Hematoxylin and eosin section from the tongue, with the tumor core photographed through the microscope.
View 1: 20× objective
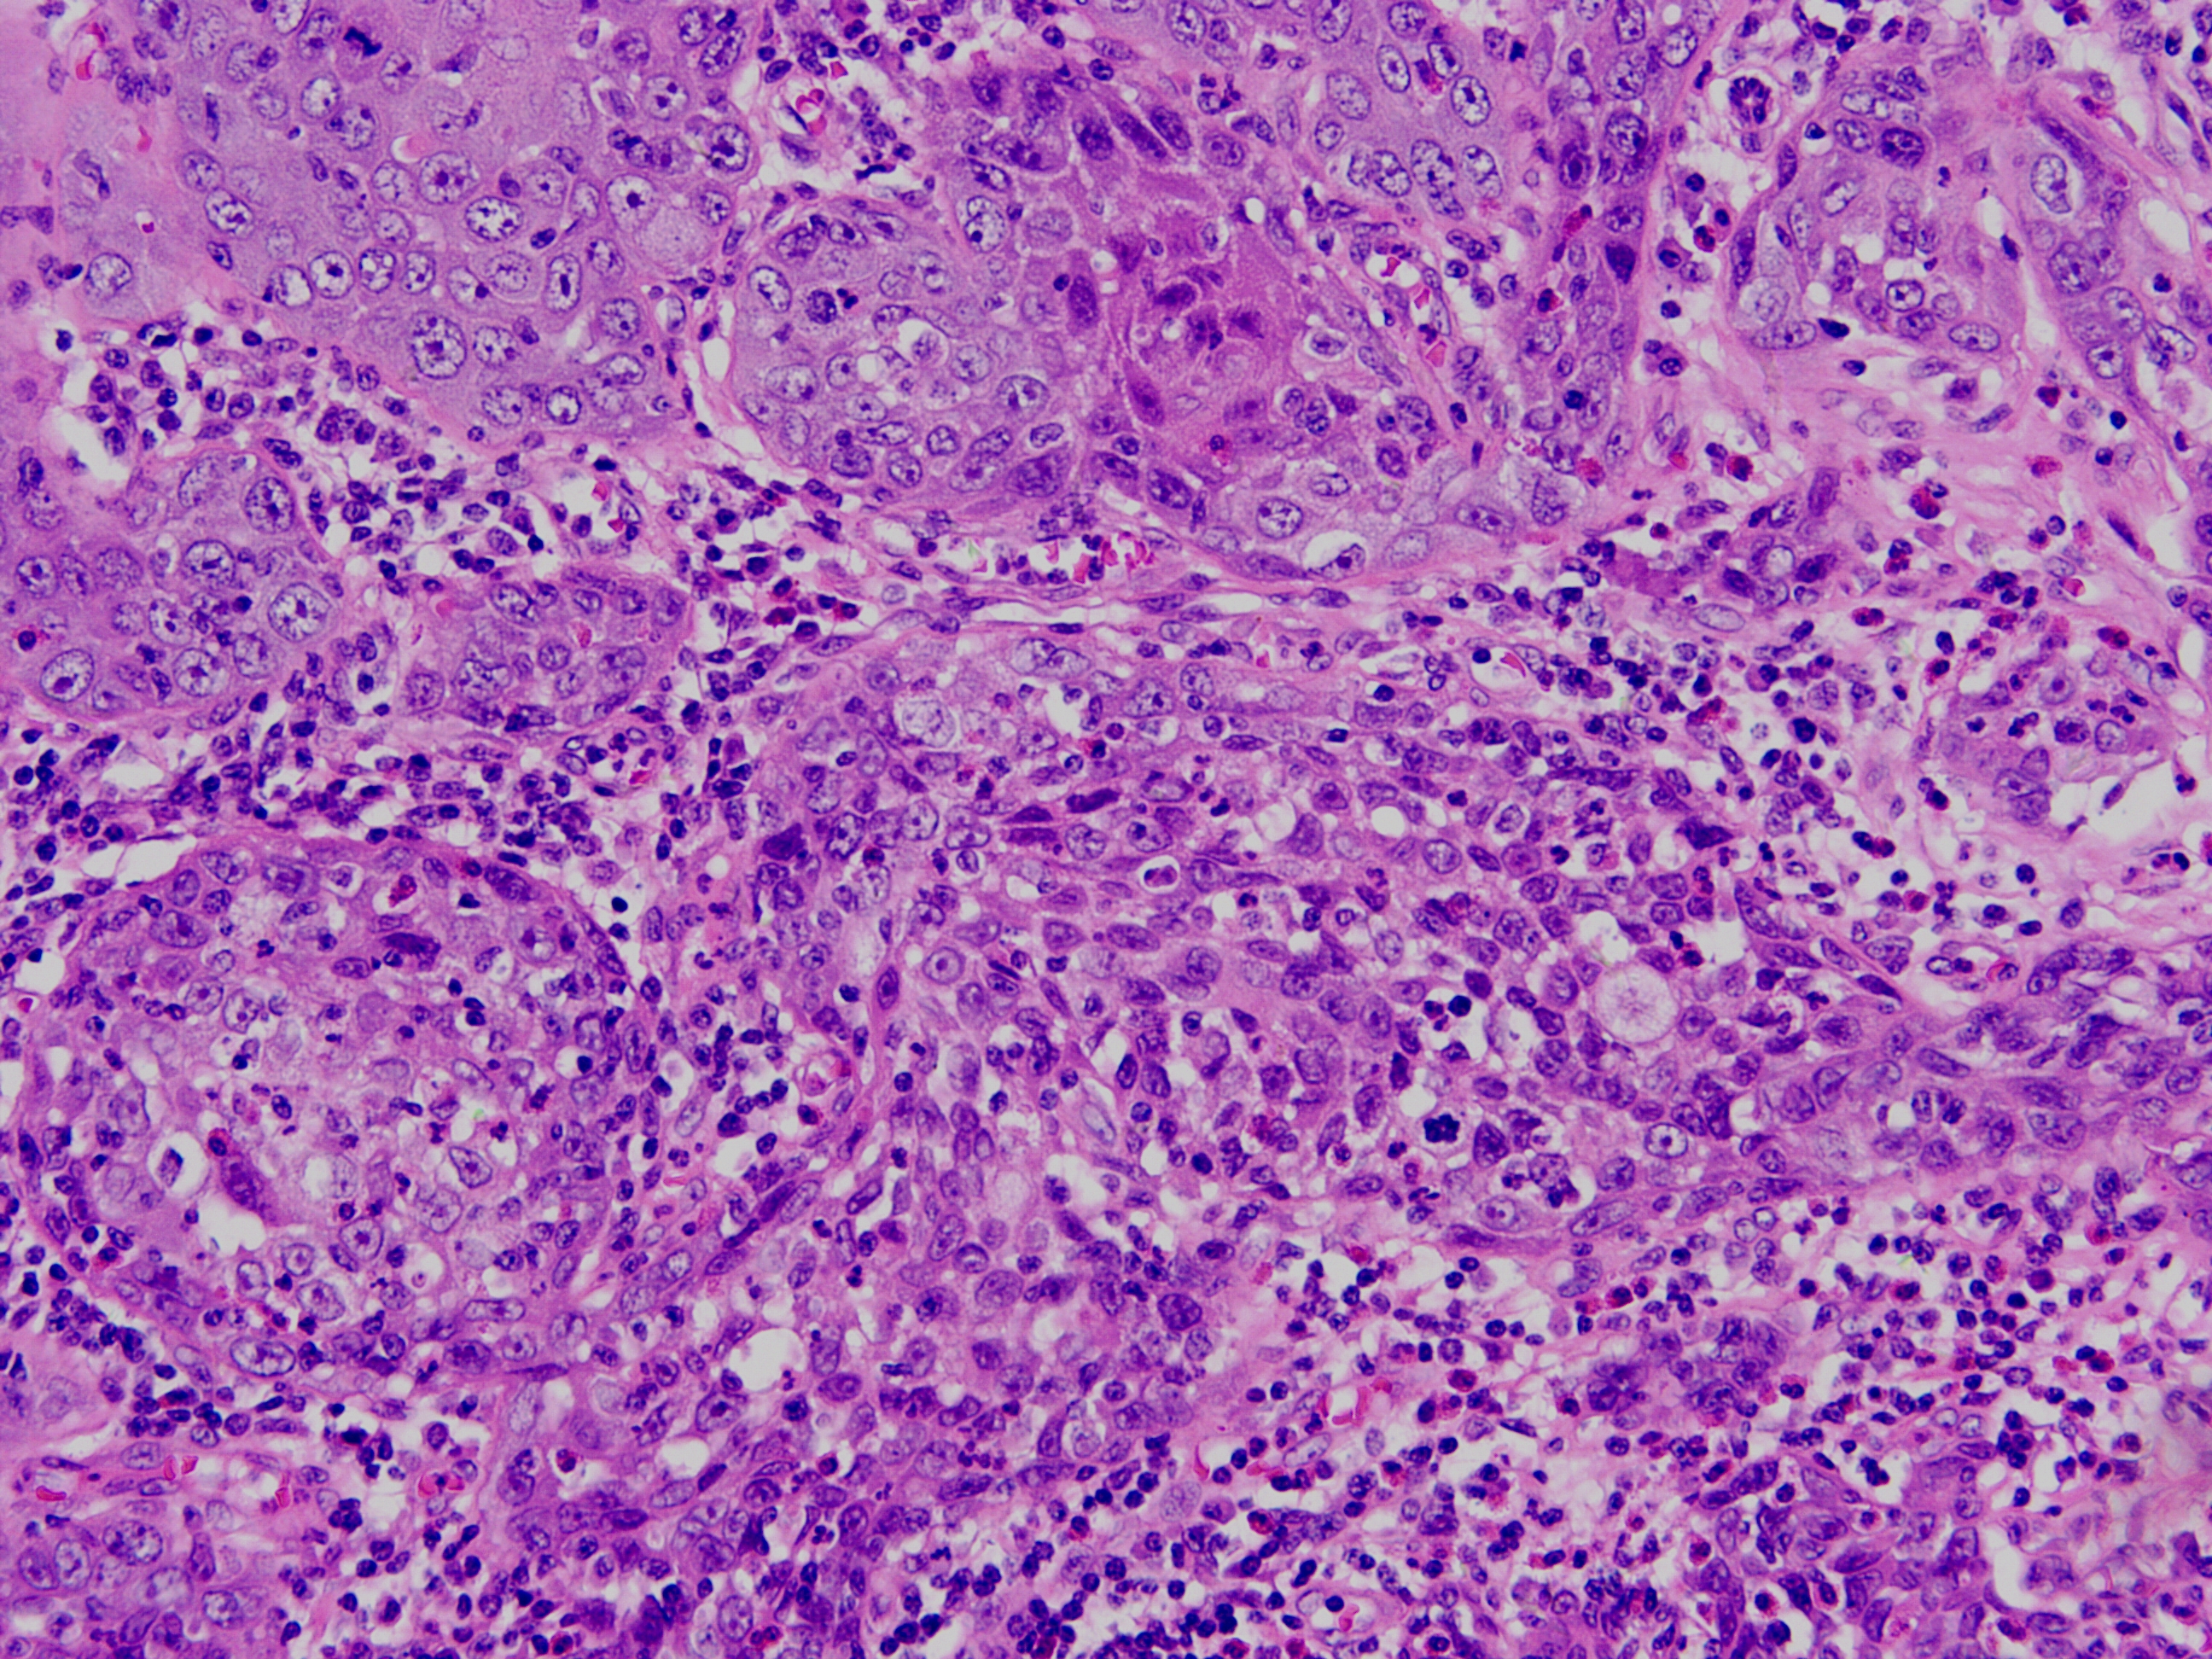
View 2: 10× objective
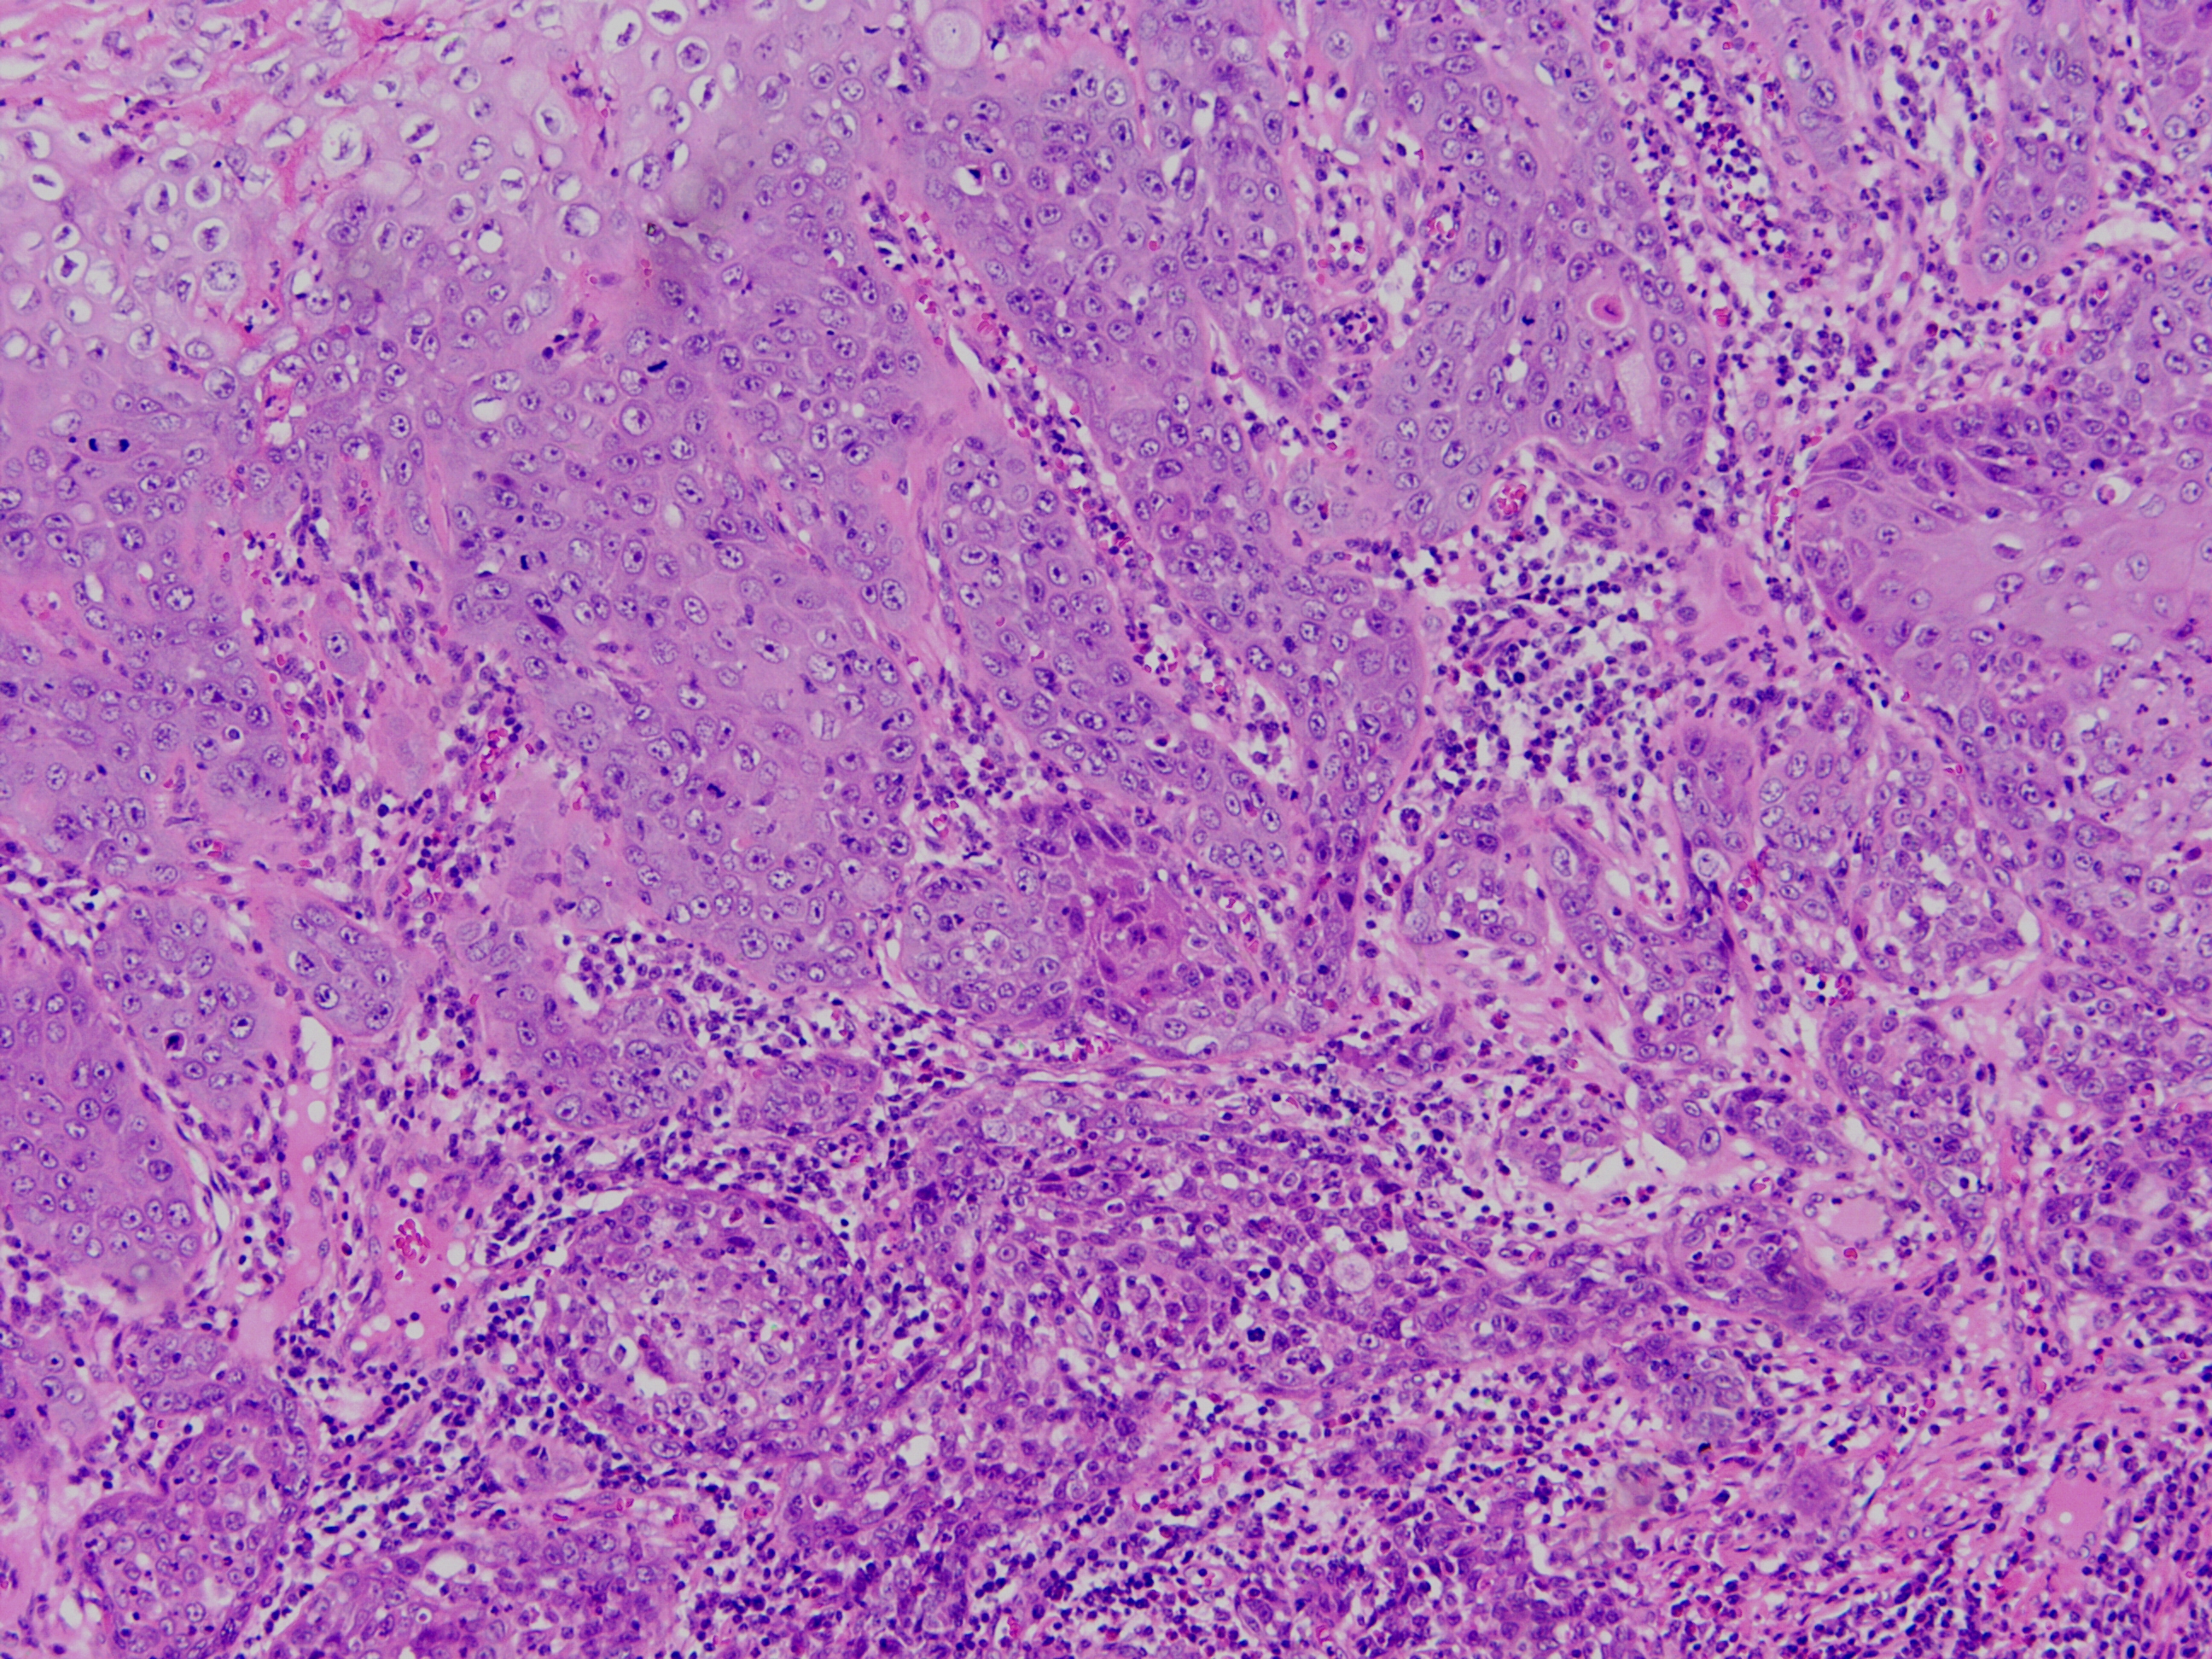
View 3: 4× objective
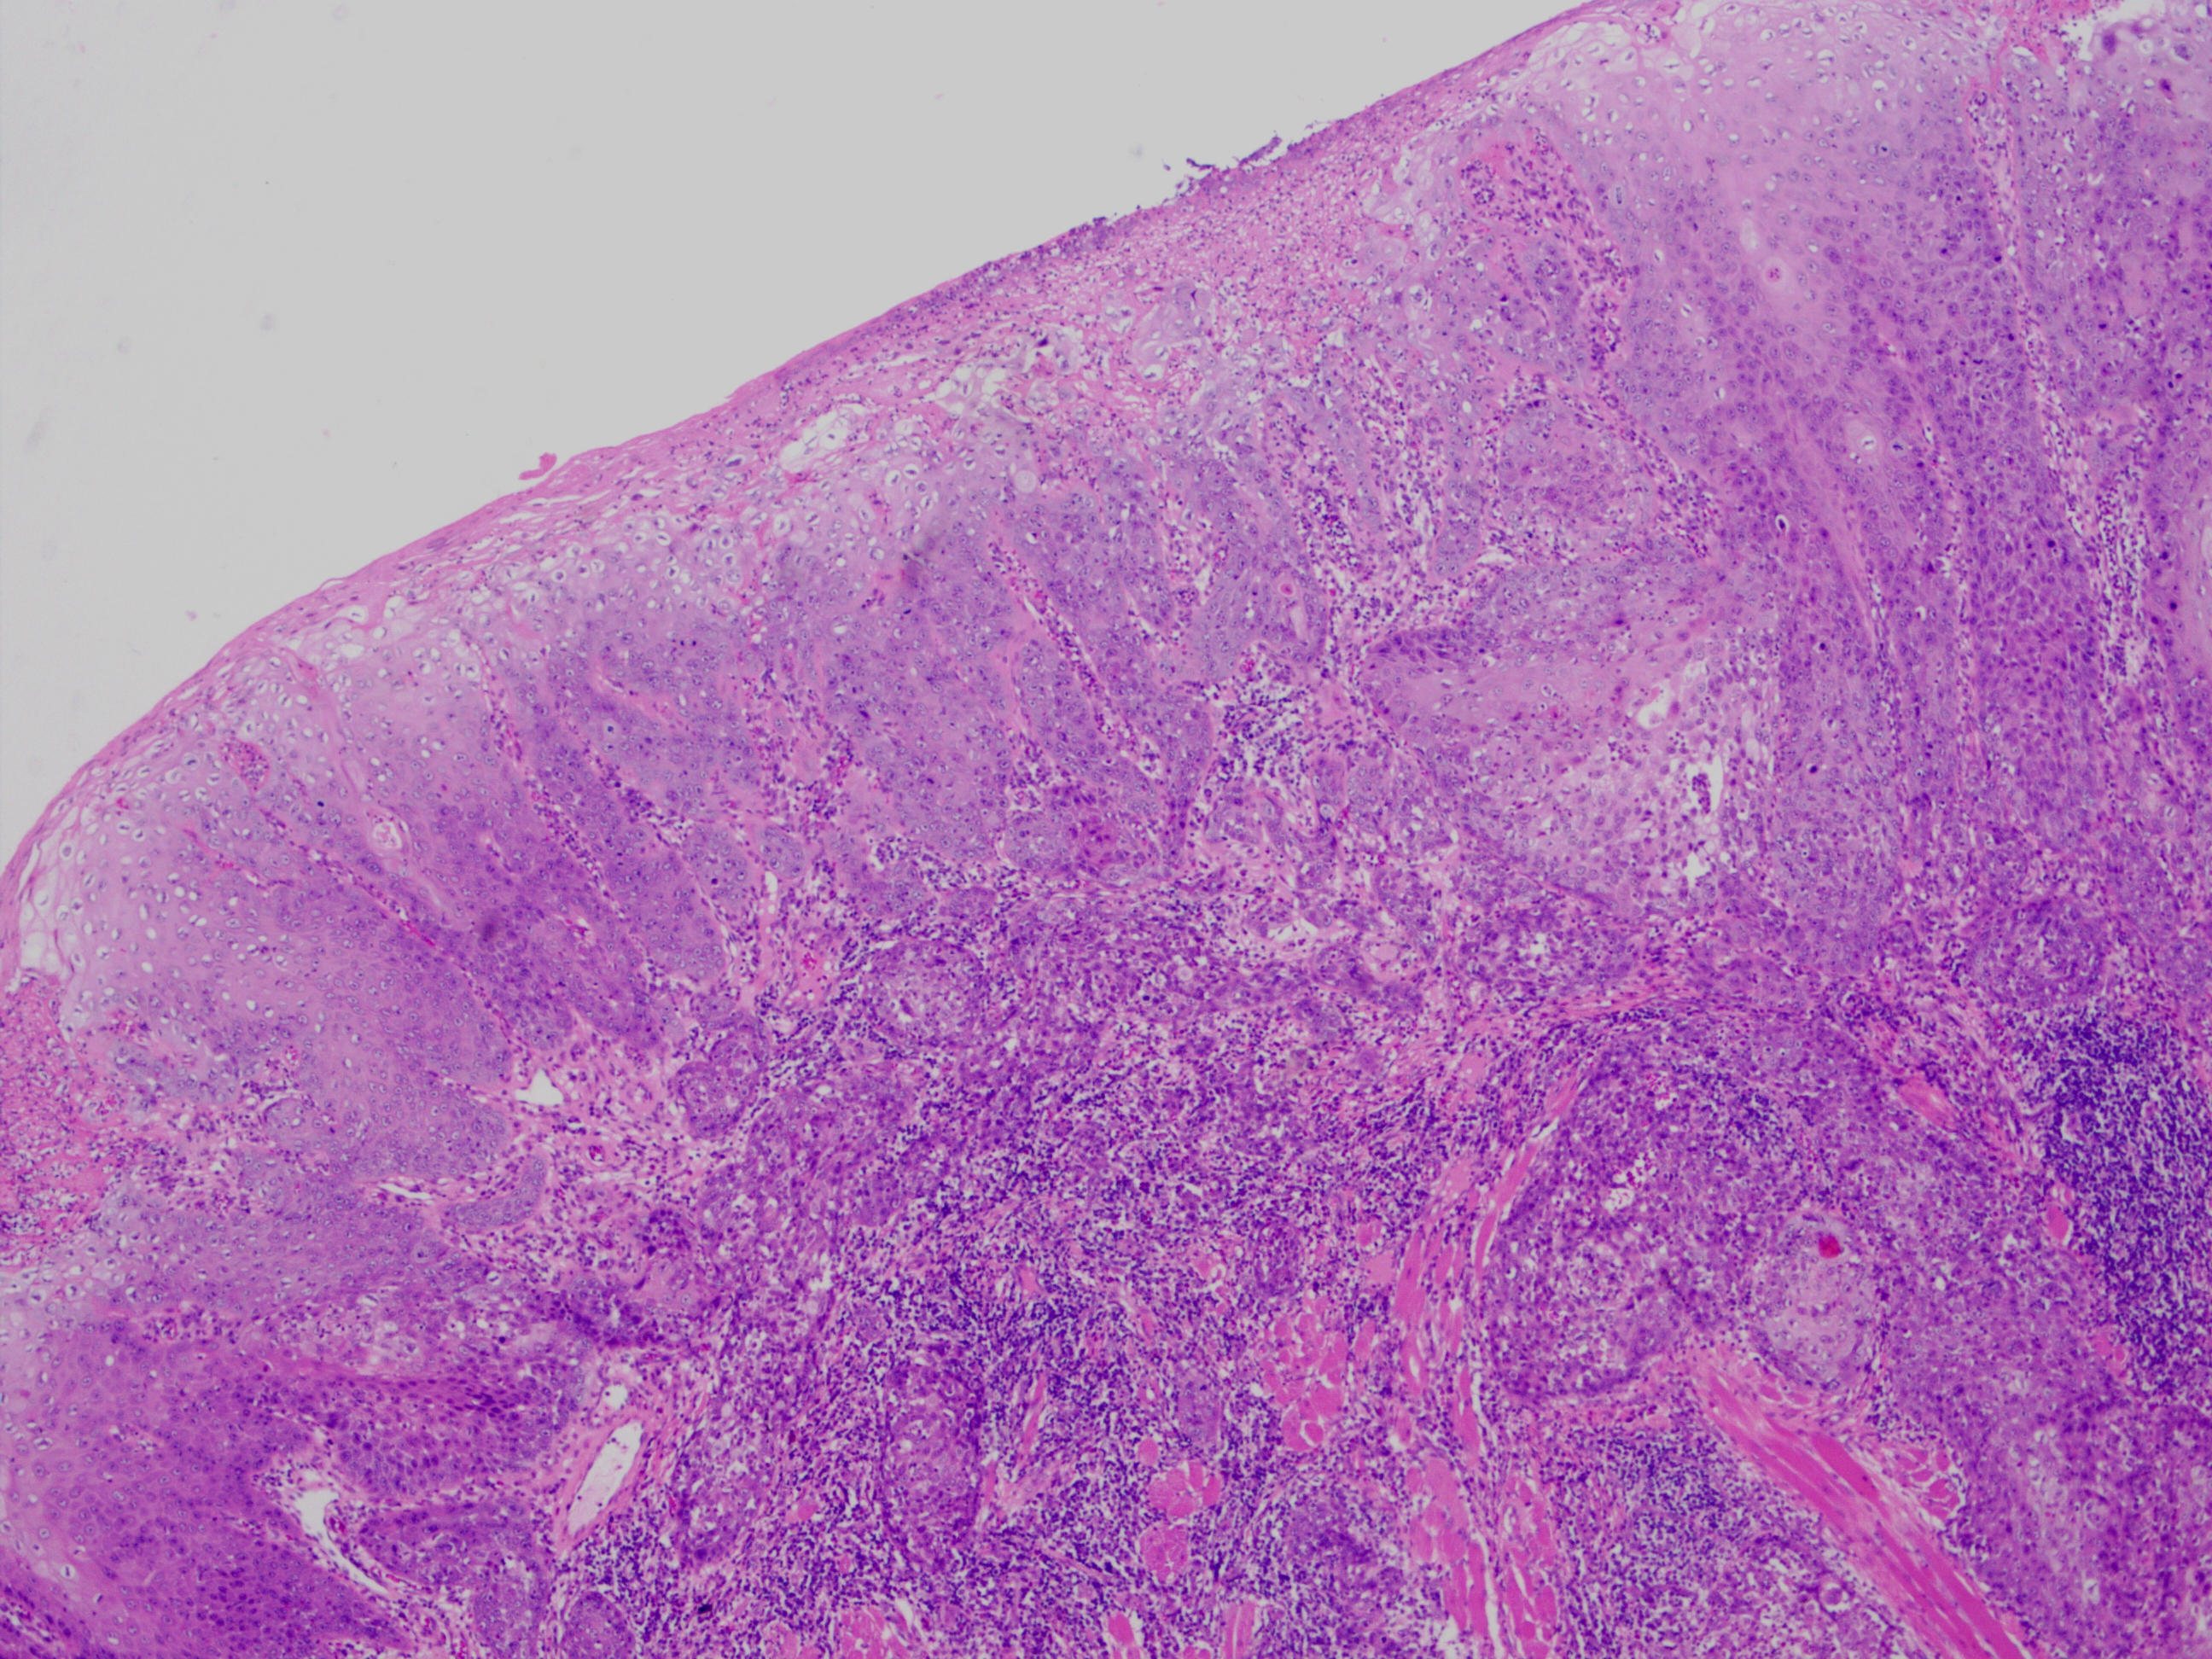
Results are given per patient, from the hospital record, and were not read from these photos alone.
The tumor was diagnosed as oral squamous cell carcinoma, moderately differentiated. The record shows no perineural invasion, vascular invasion or regional lymph node metastasis. The record gives the resection margin as clear of tumor.